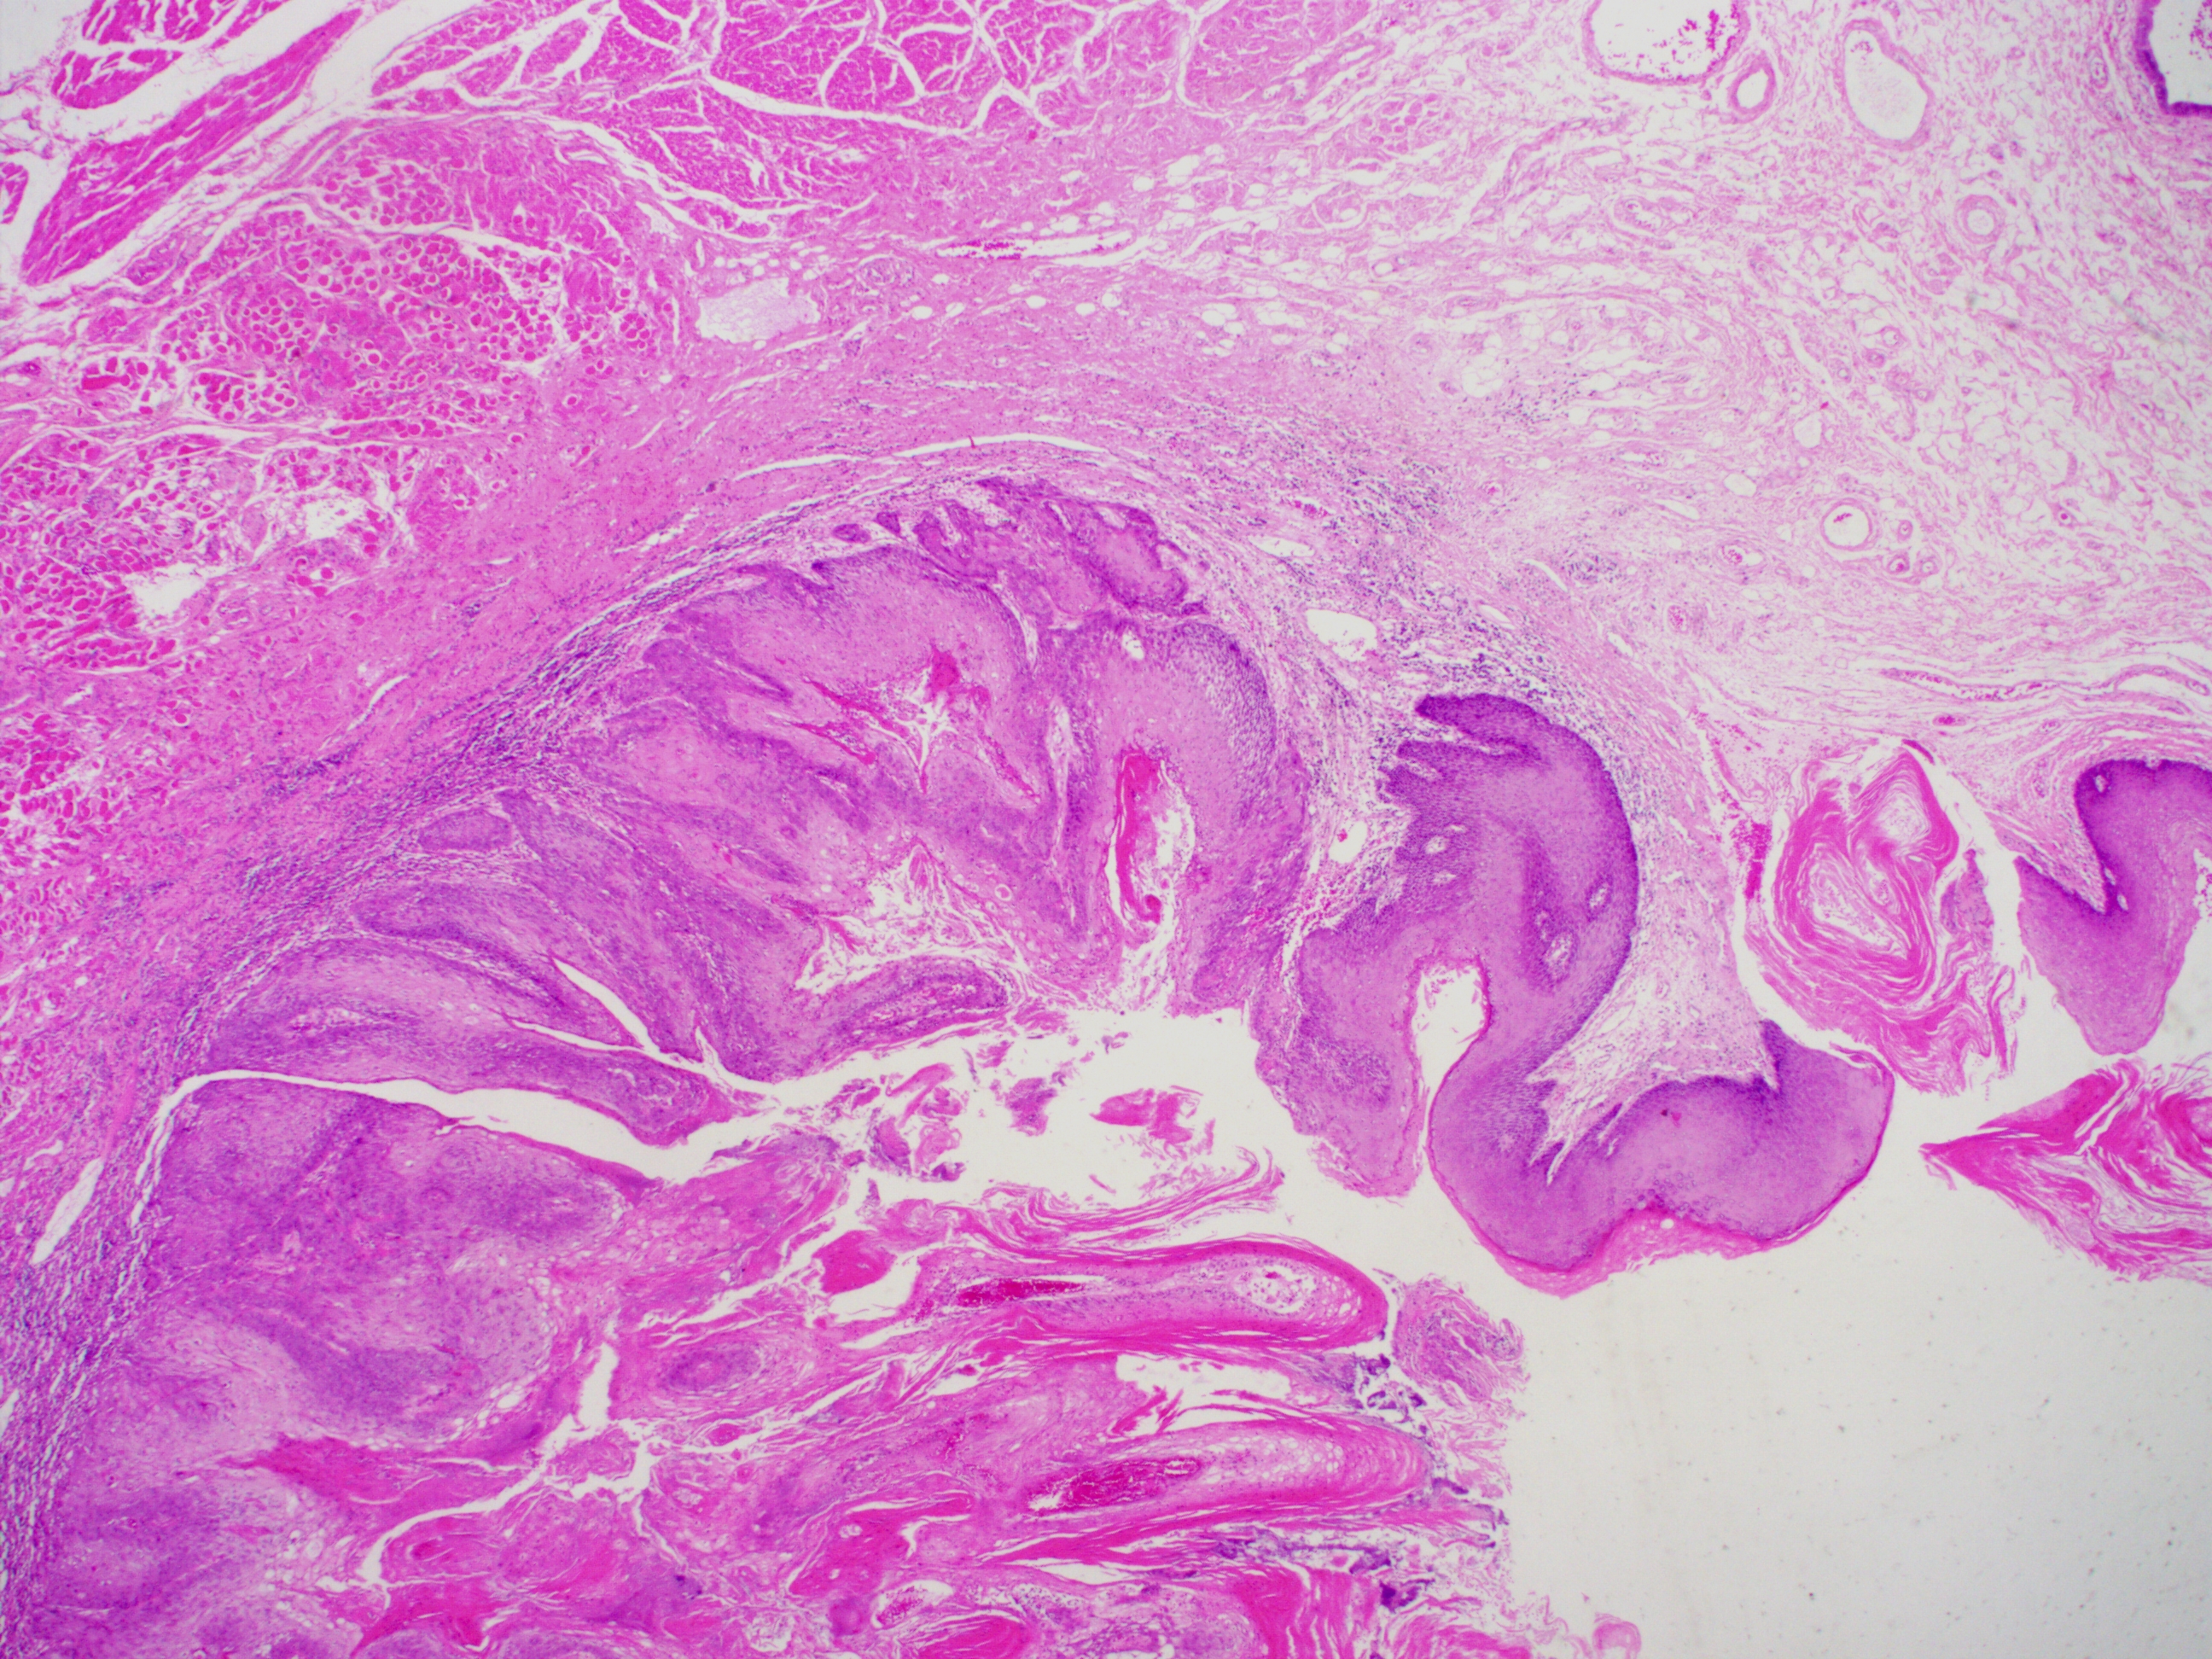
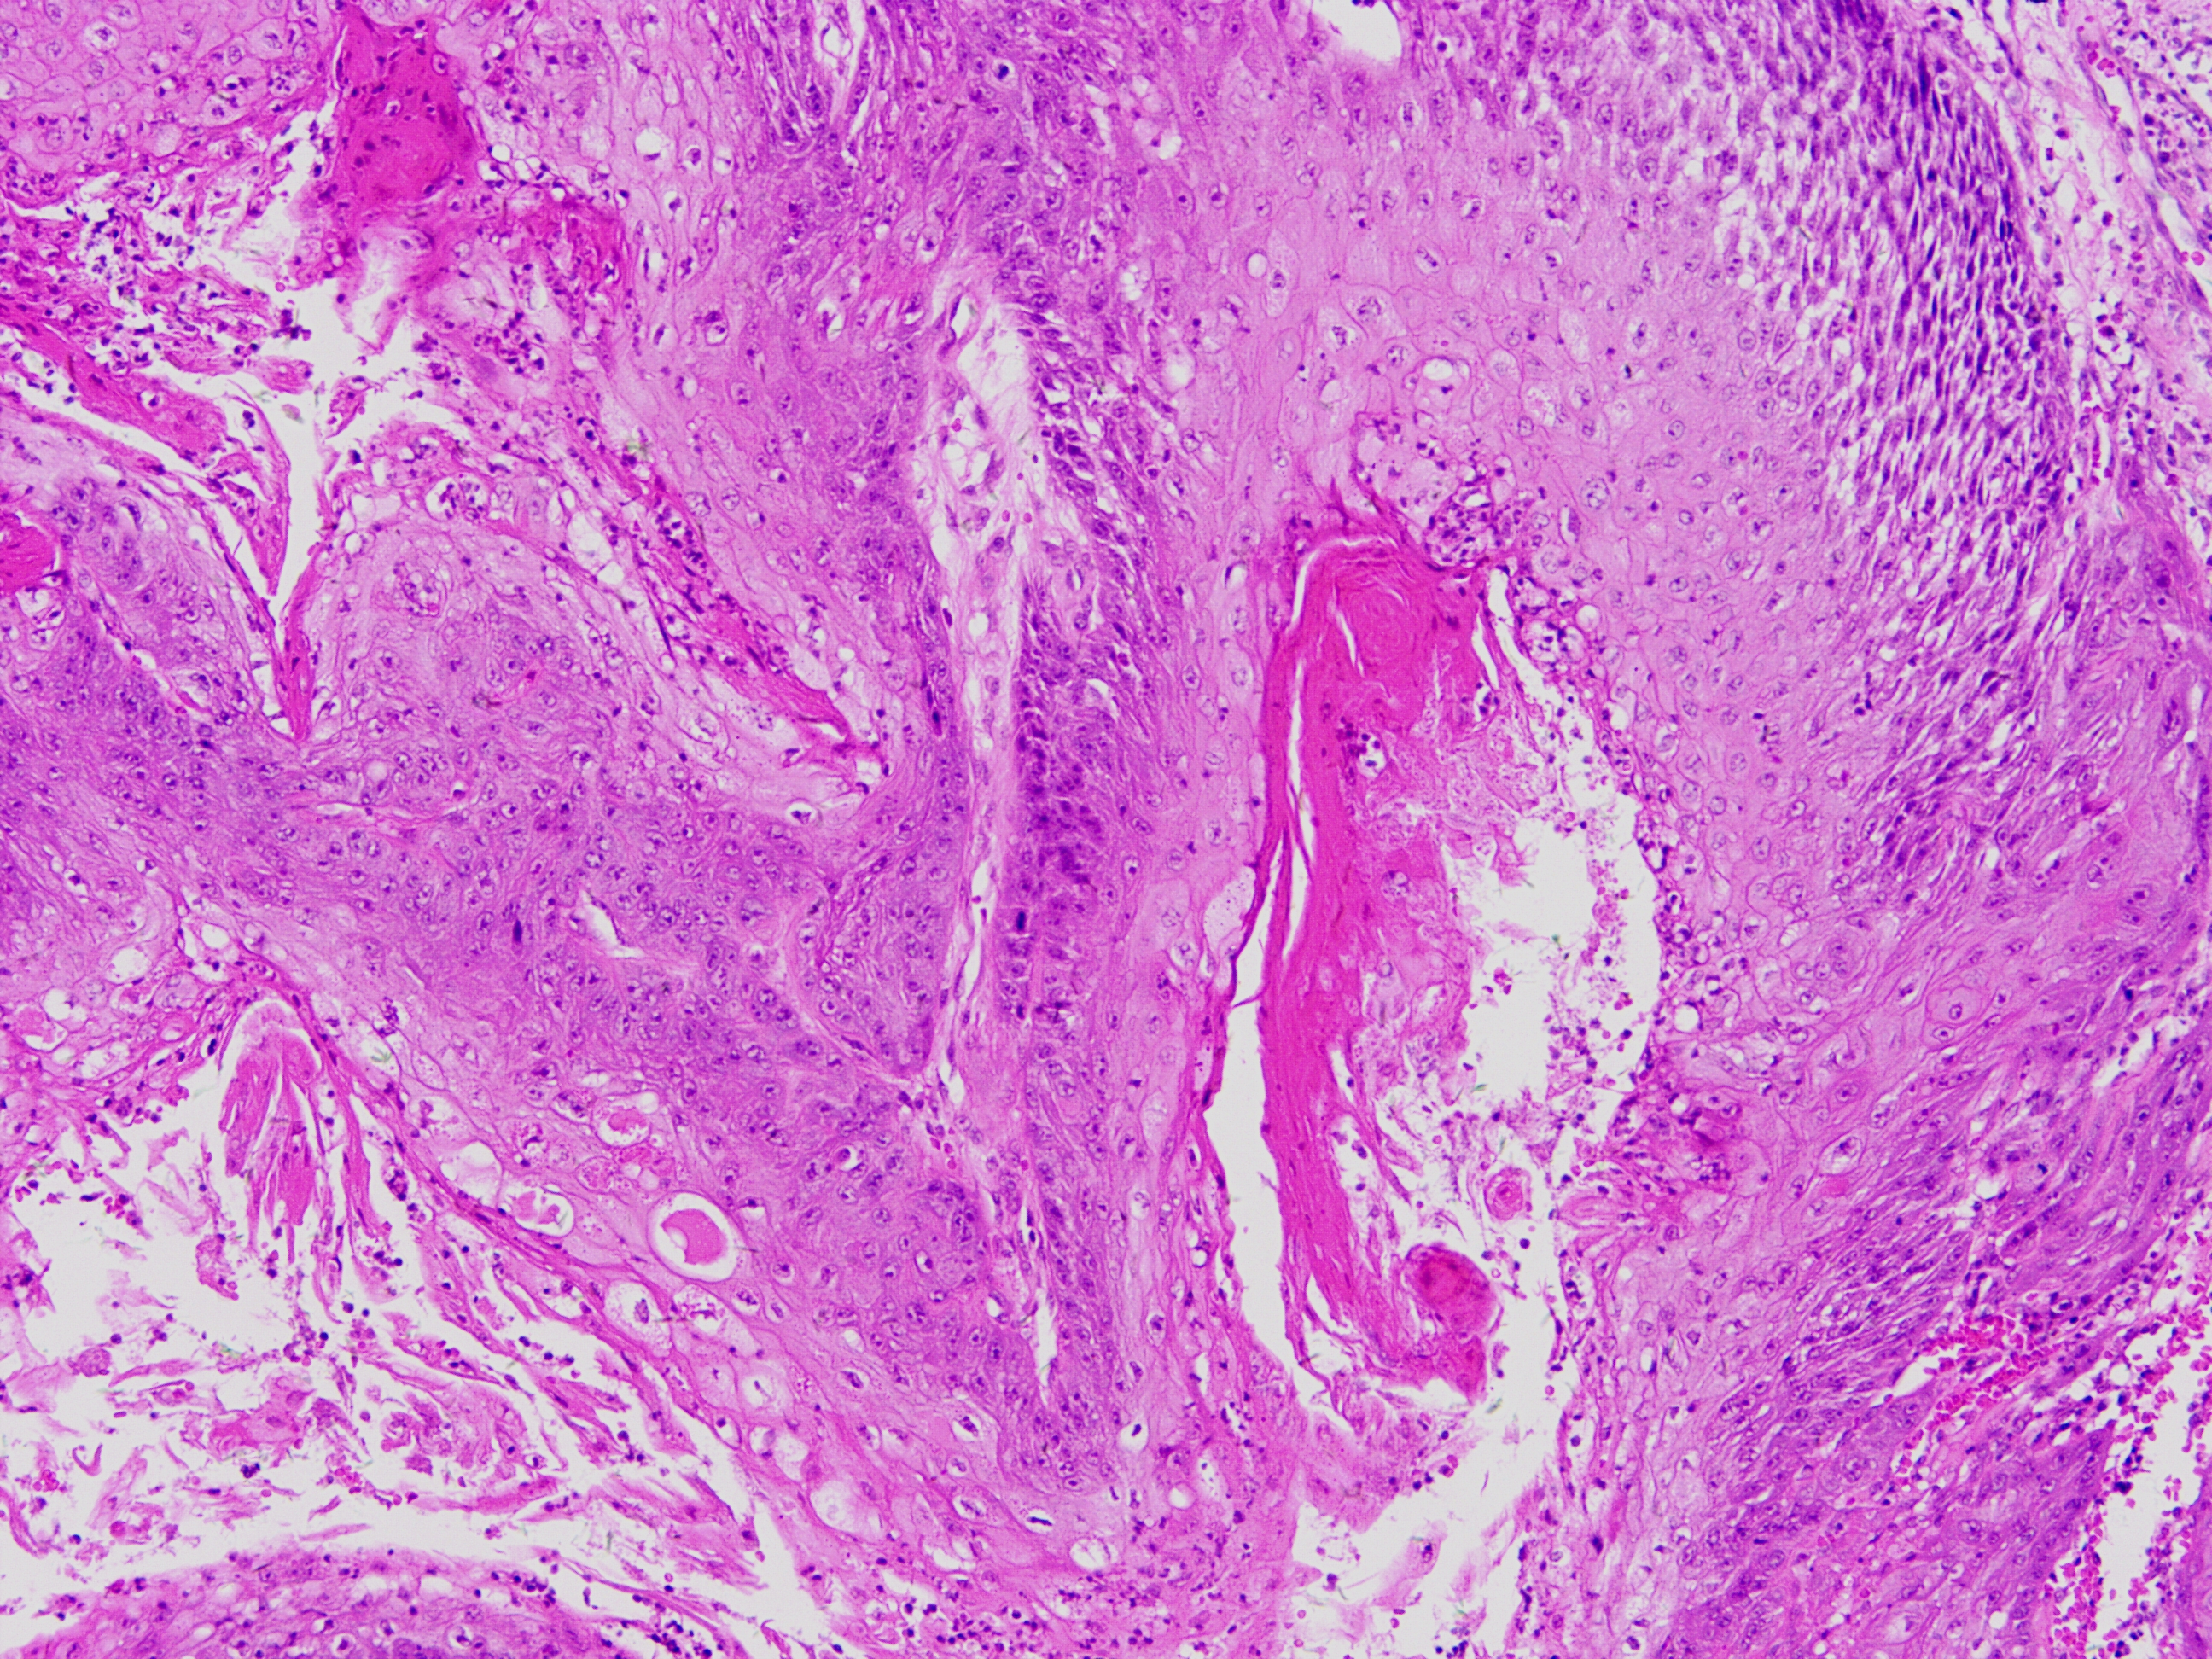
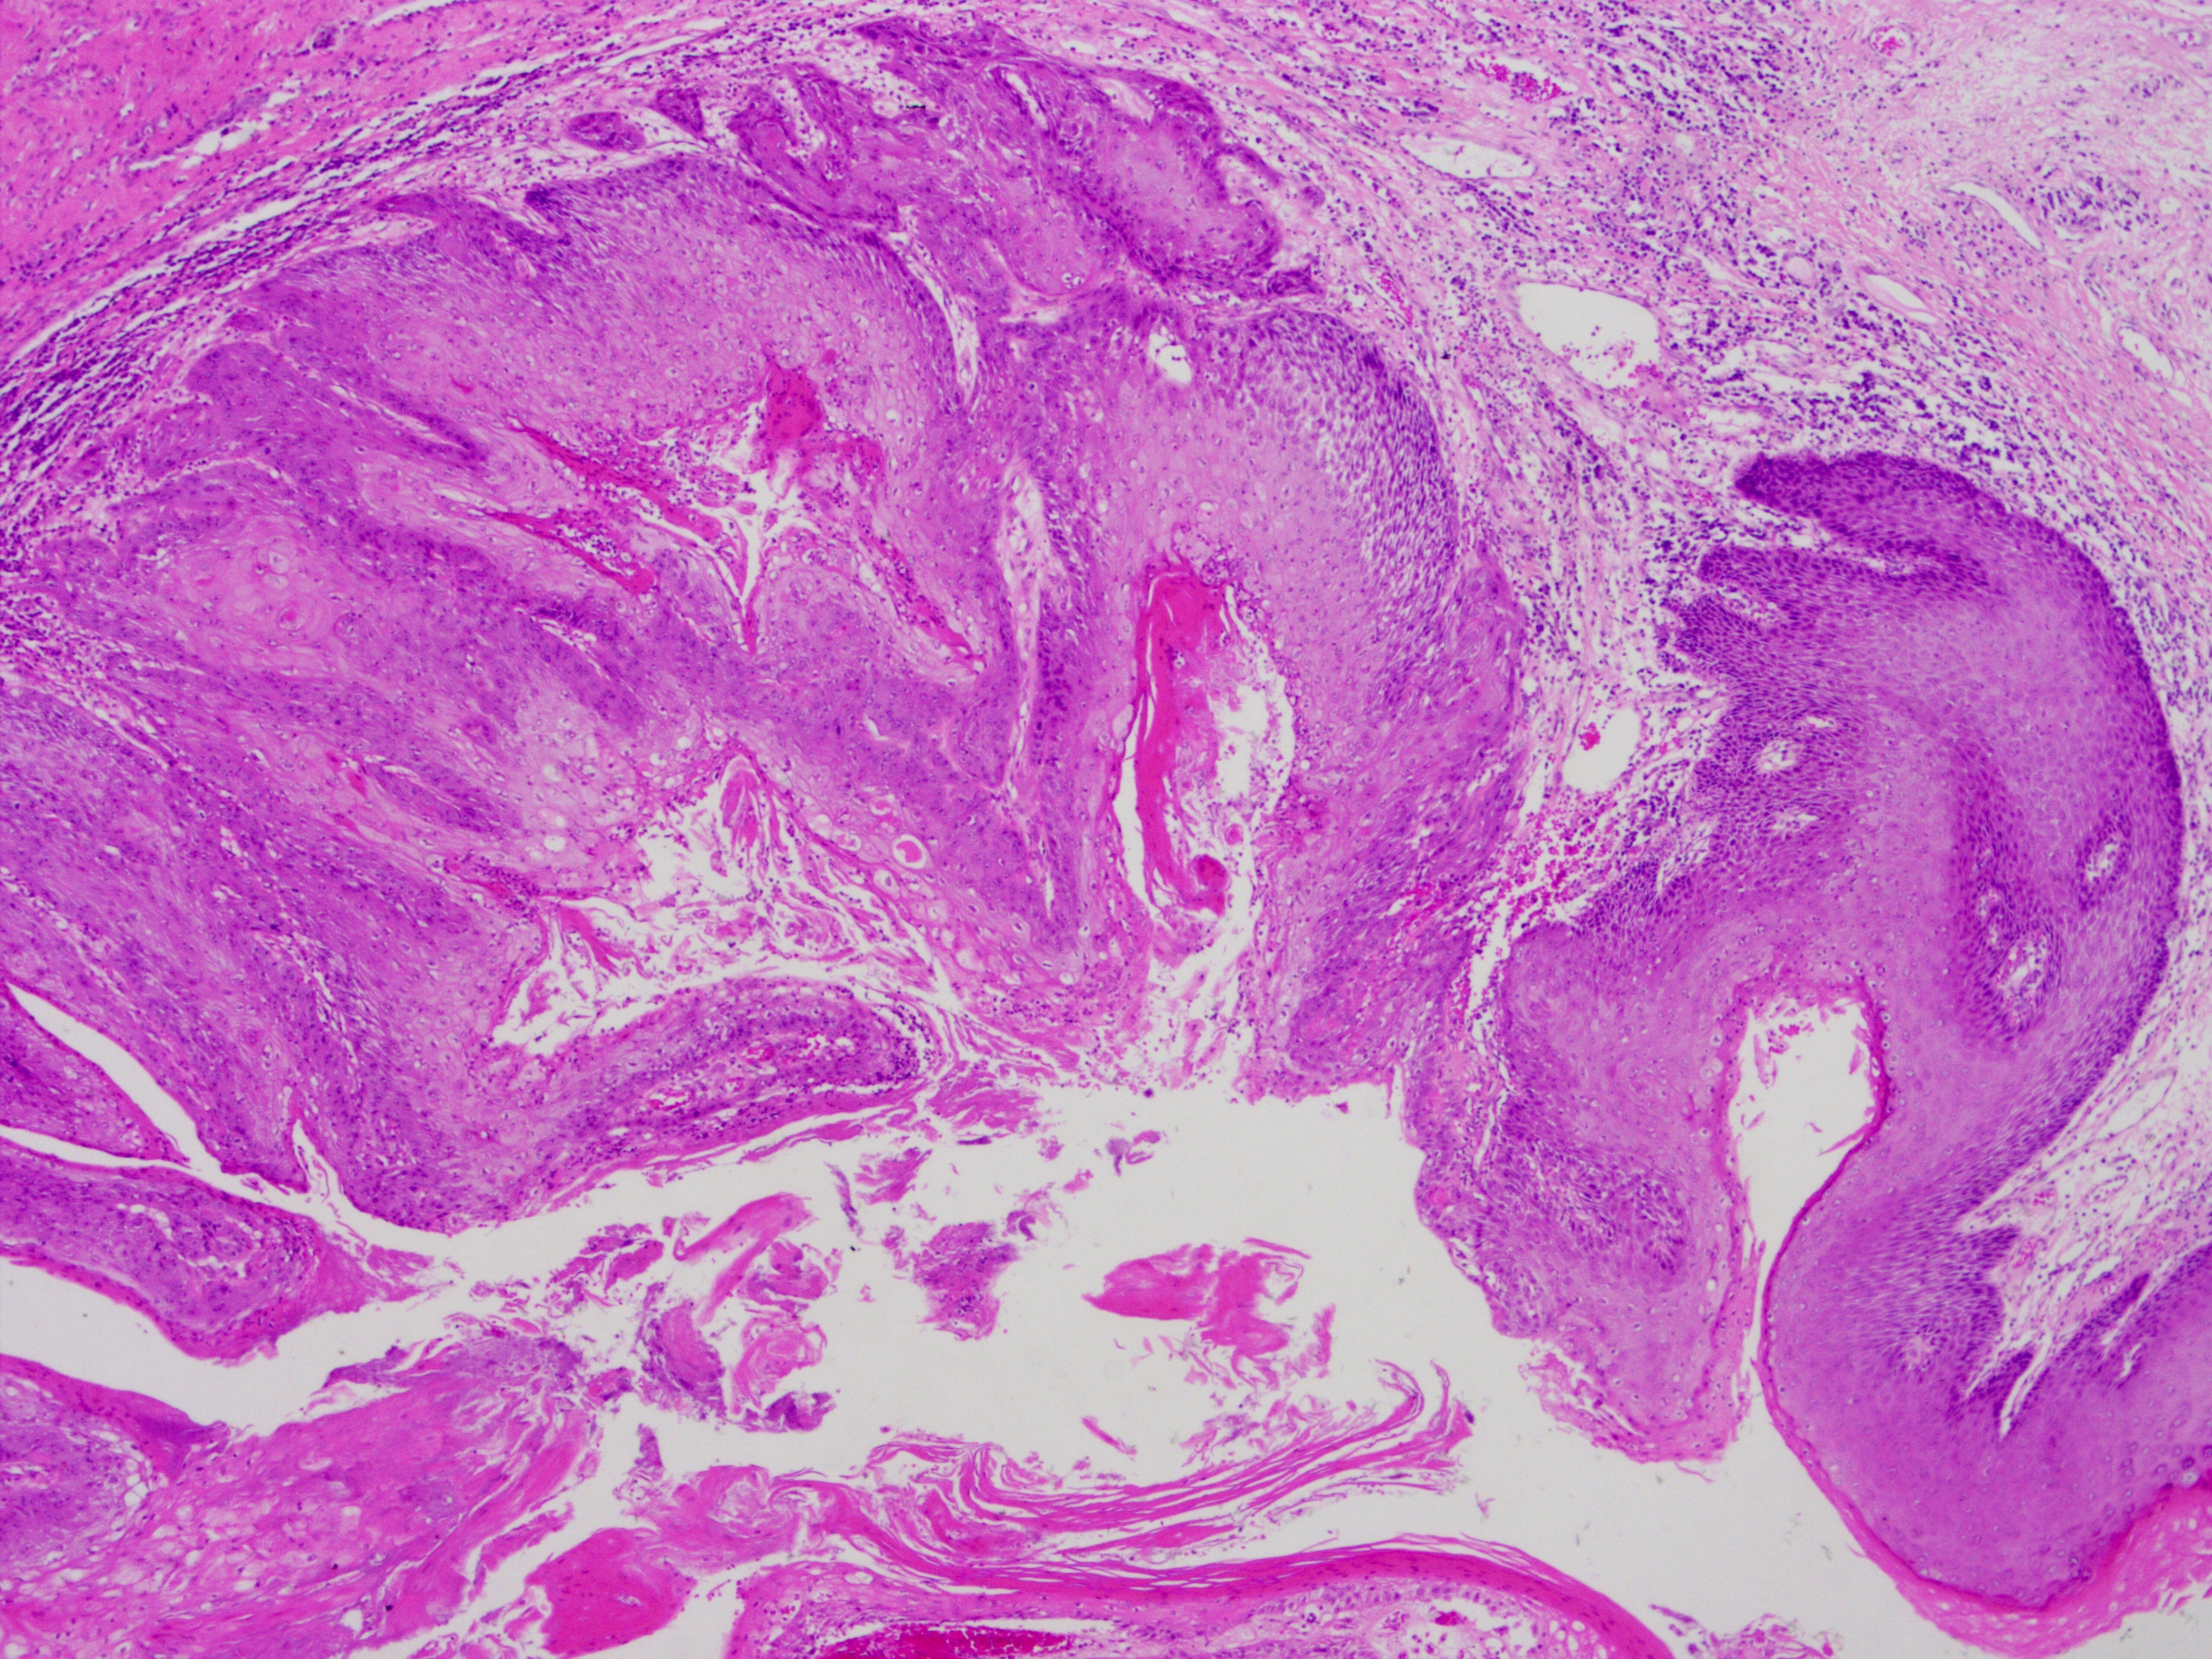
H&E section from the tongue showing the tumor at ×20, ×100 and ×40, in that order.
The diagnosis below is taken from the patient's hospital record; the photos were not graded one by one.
{
  "diagnosis": "oral squamous cell carcinoma",
  "differentiation": "well differentiated"
}